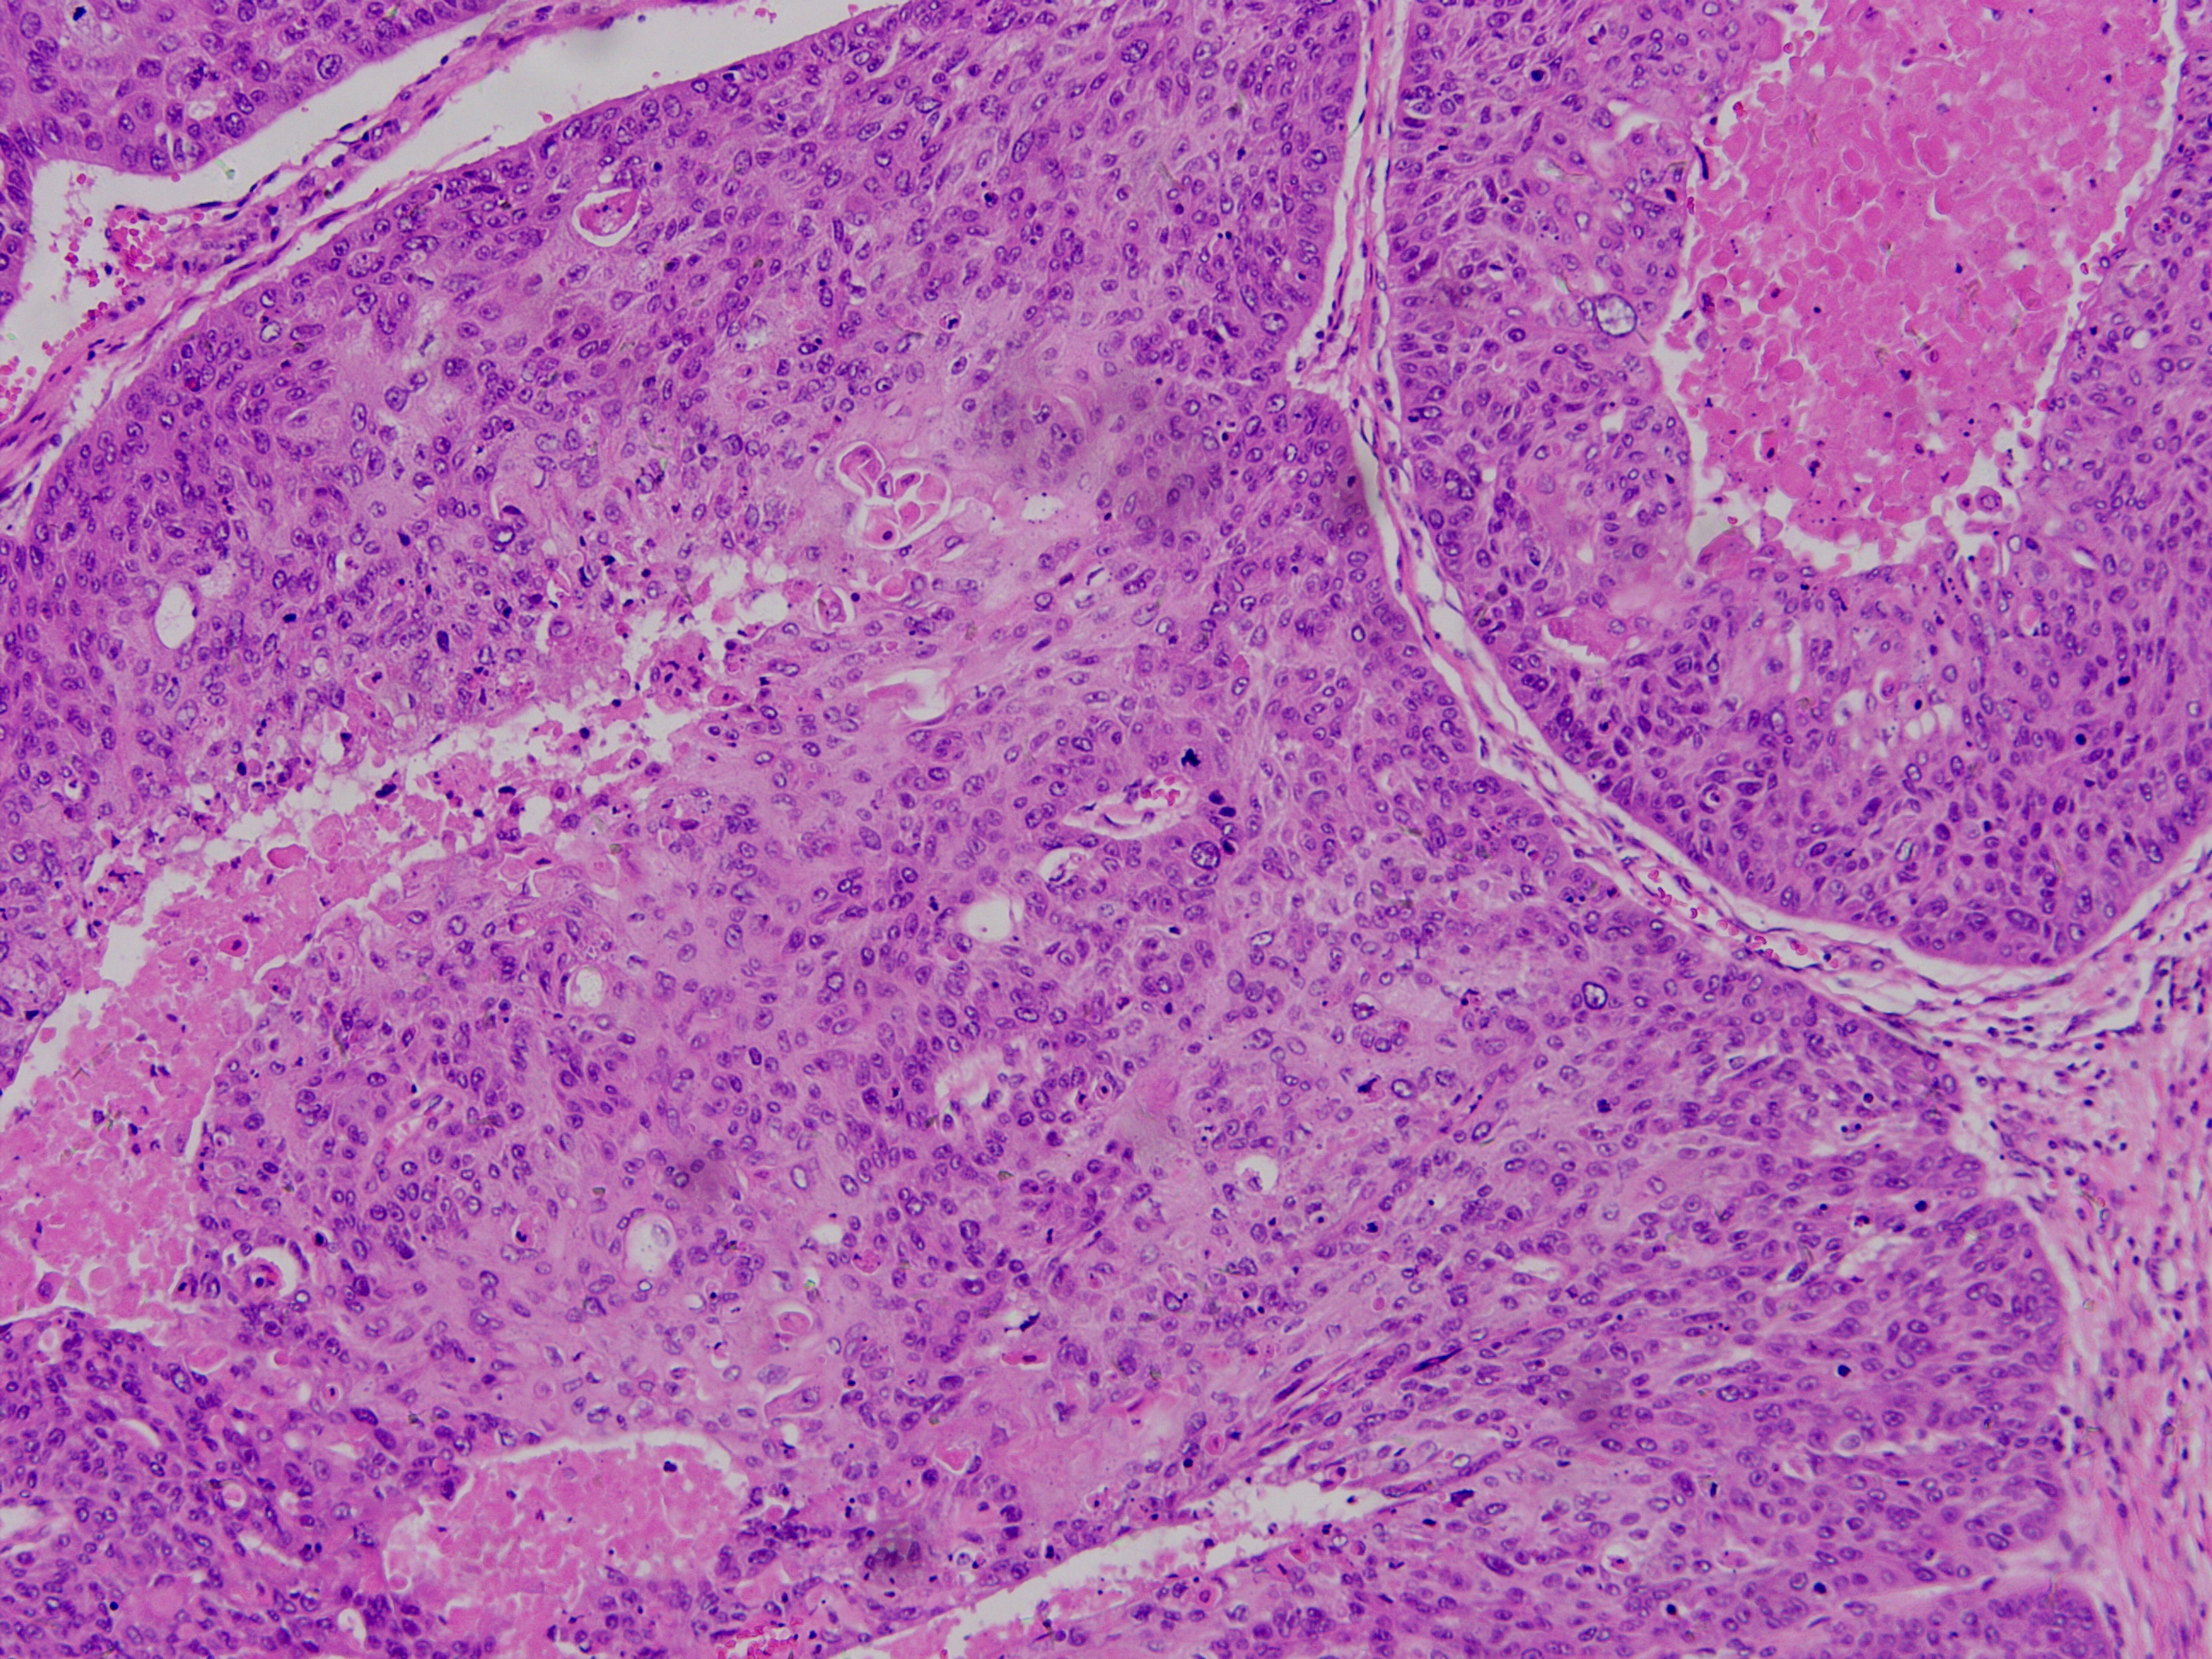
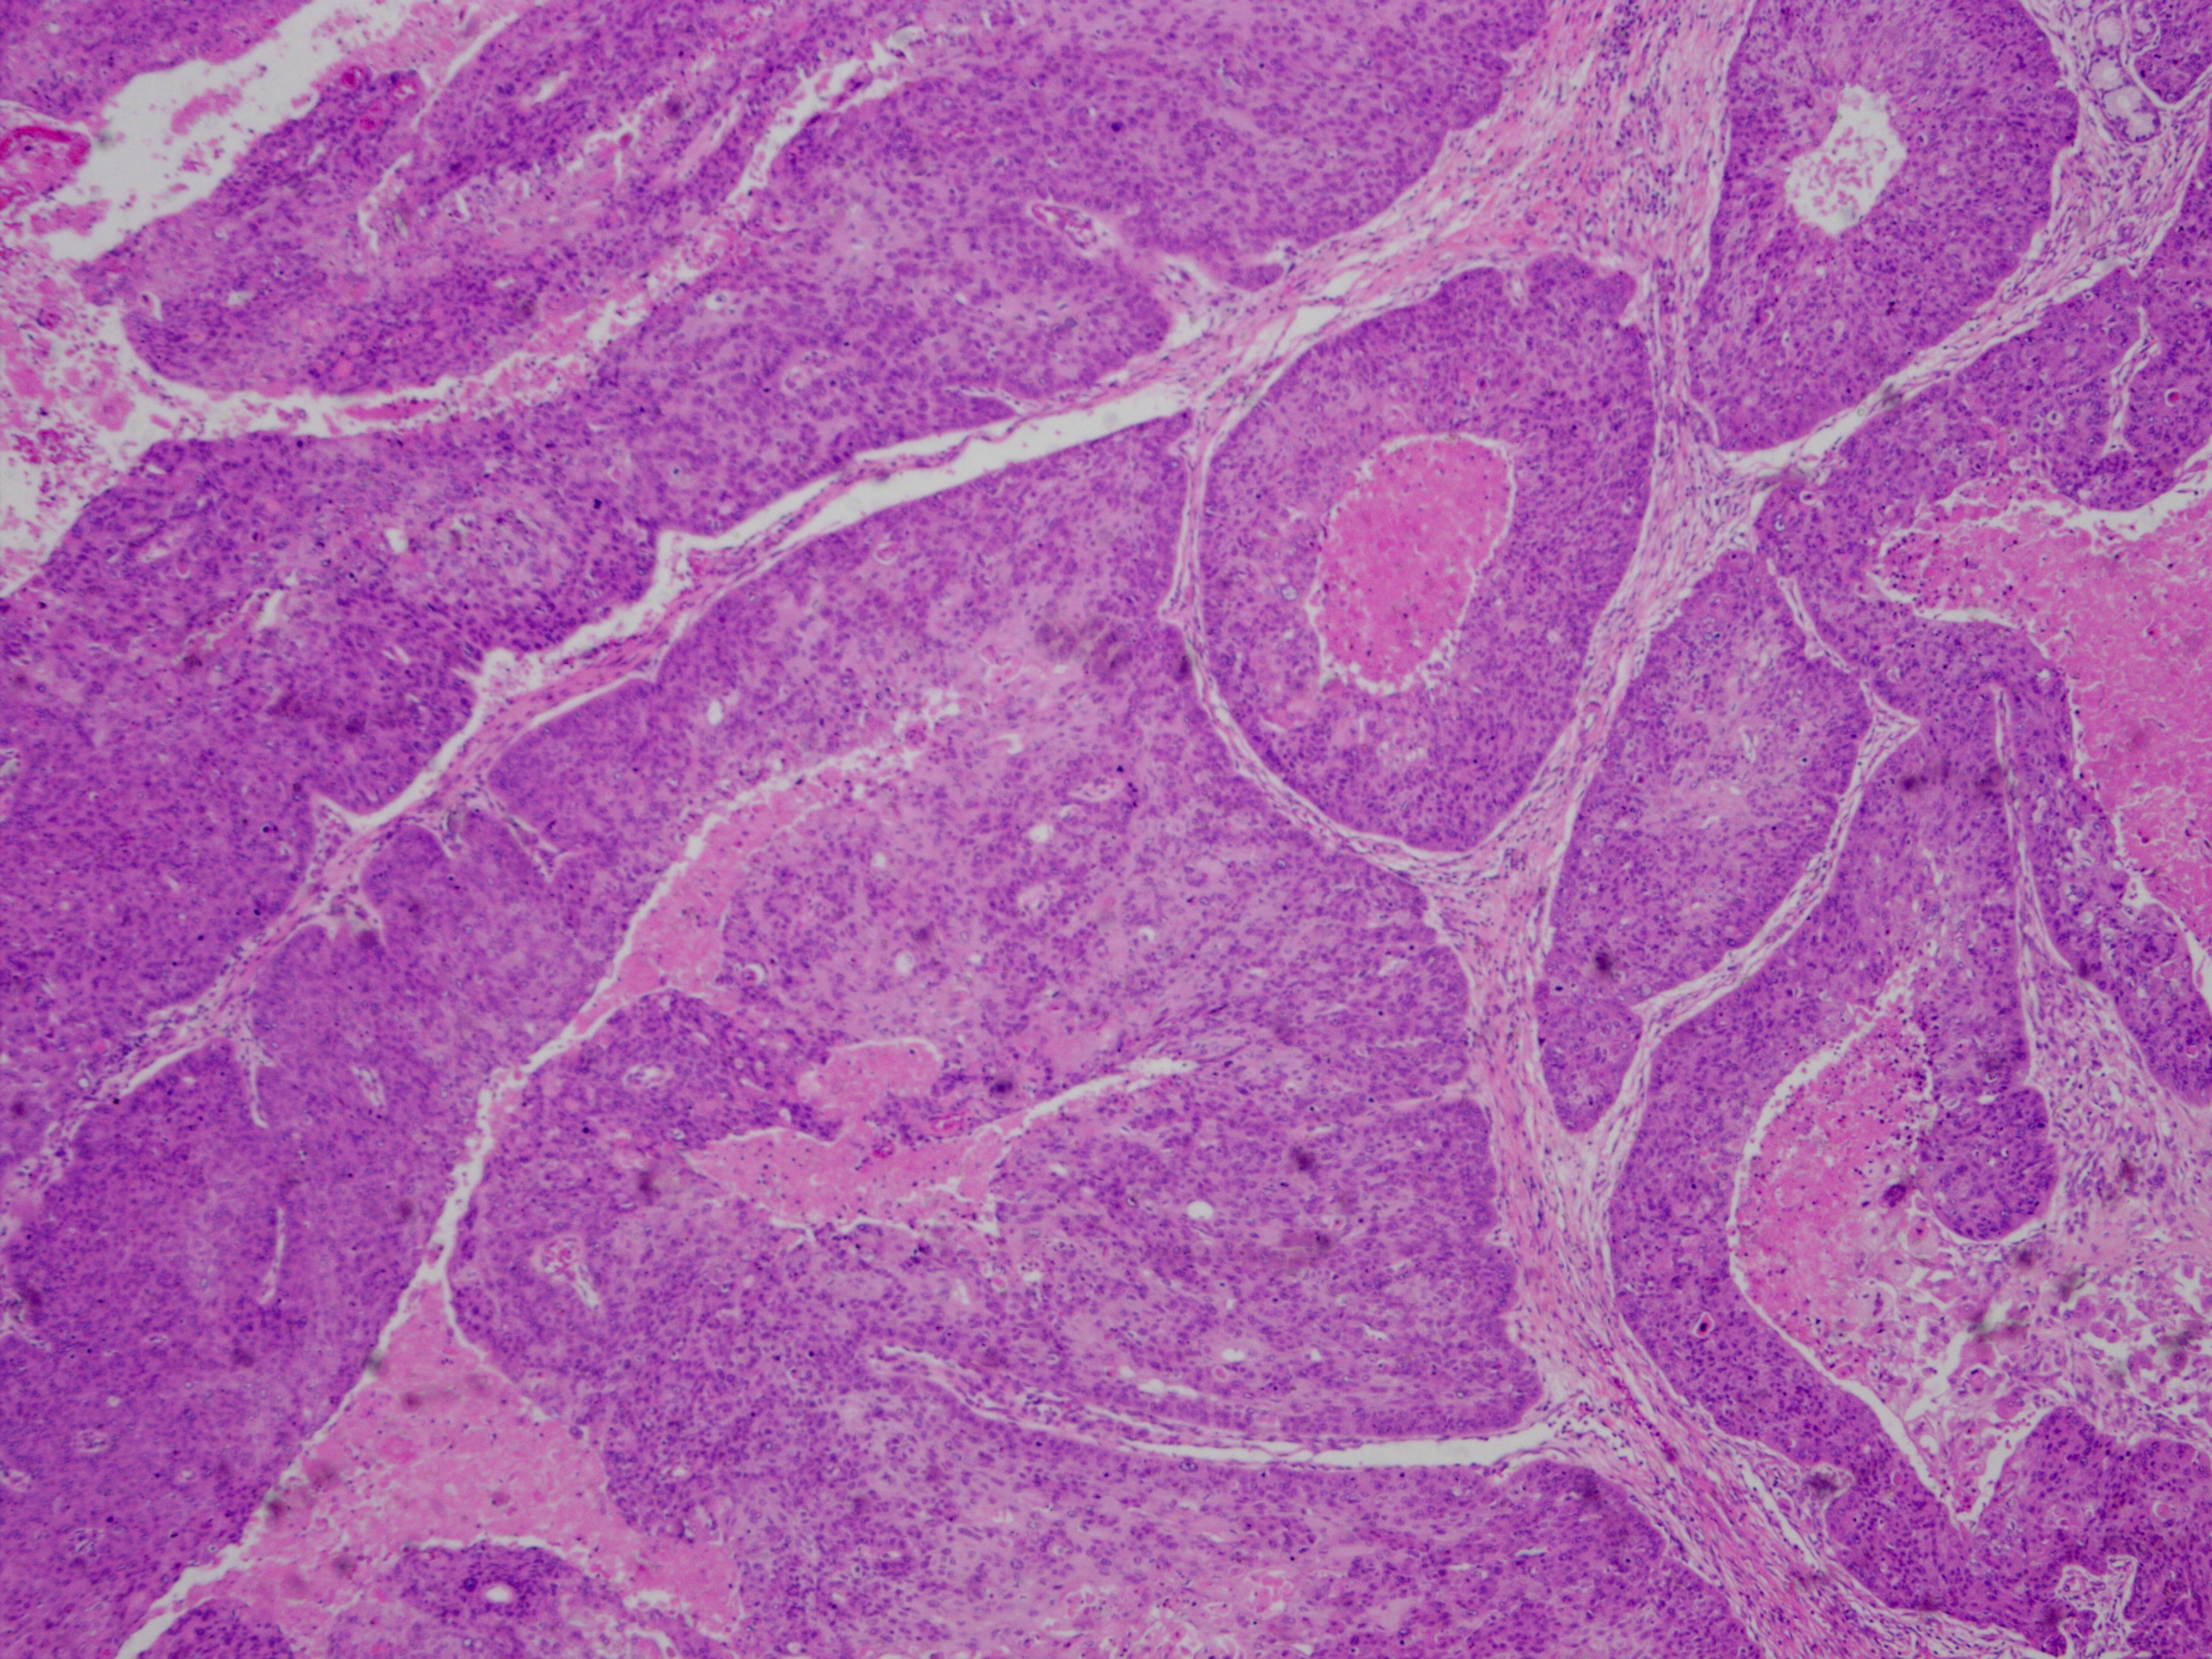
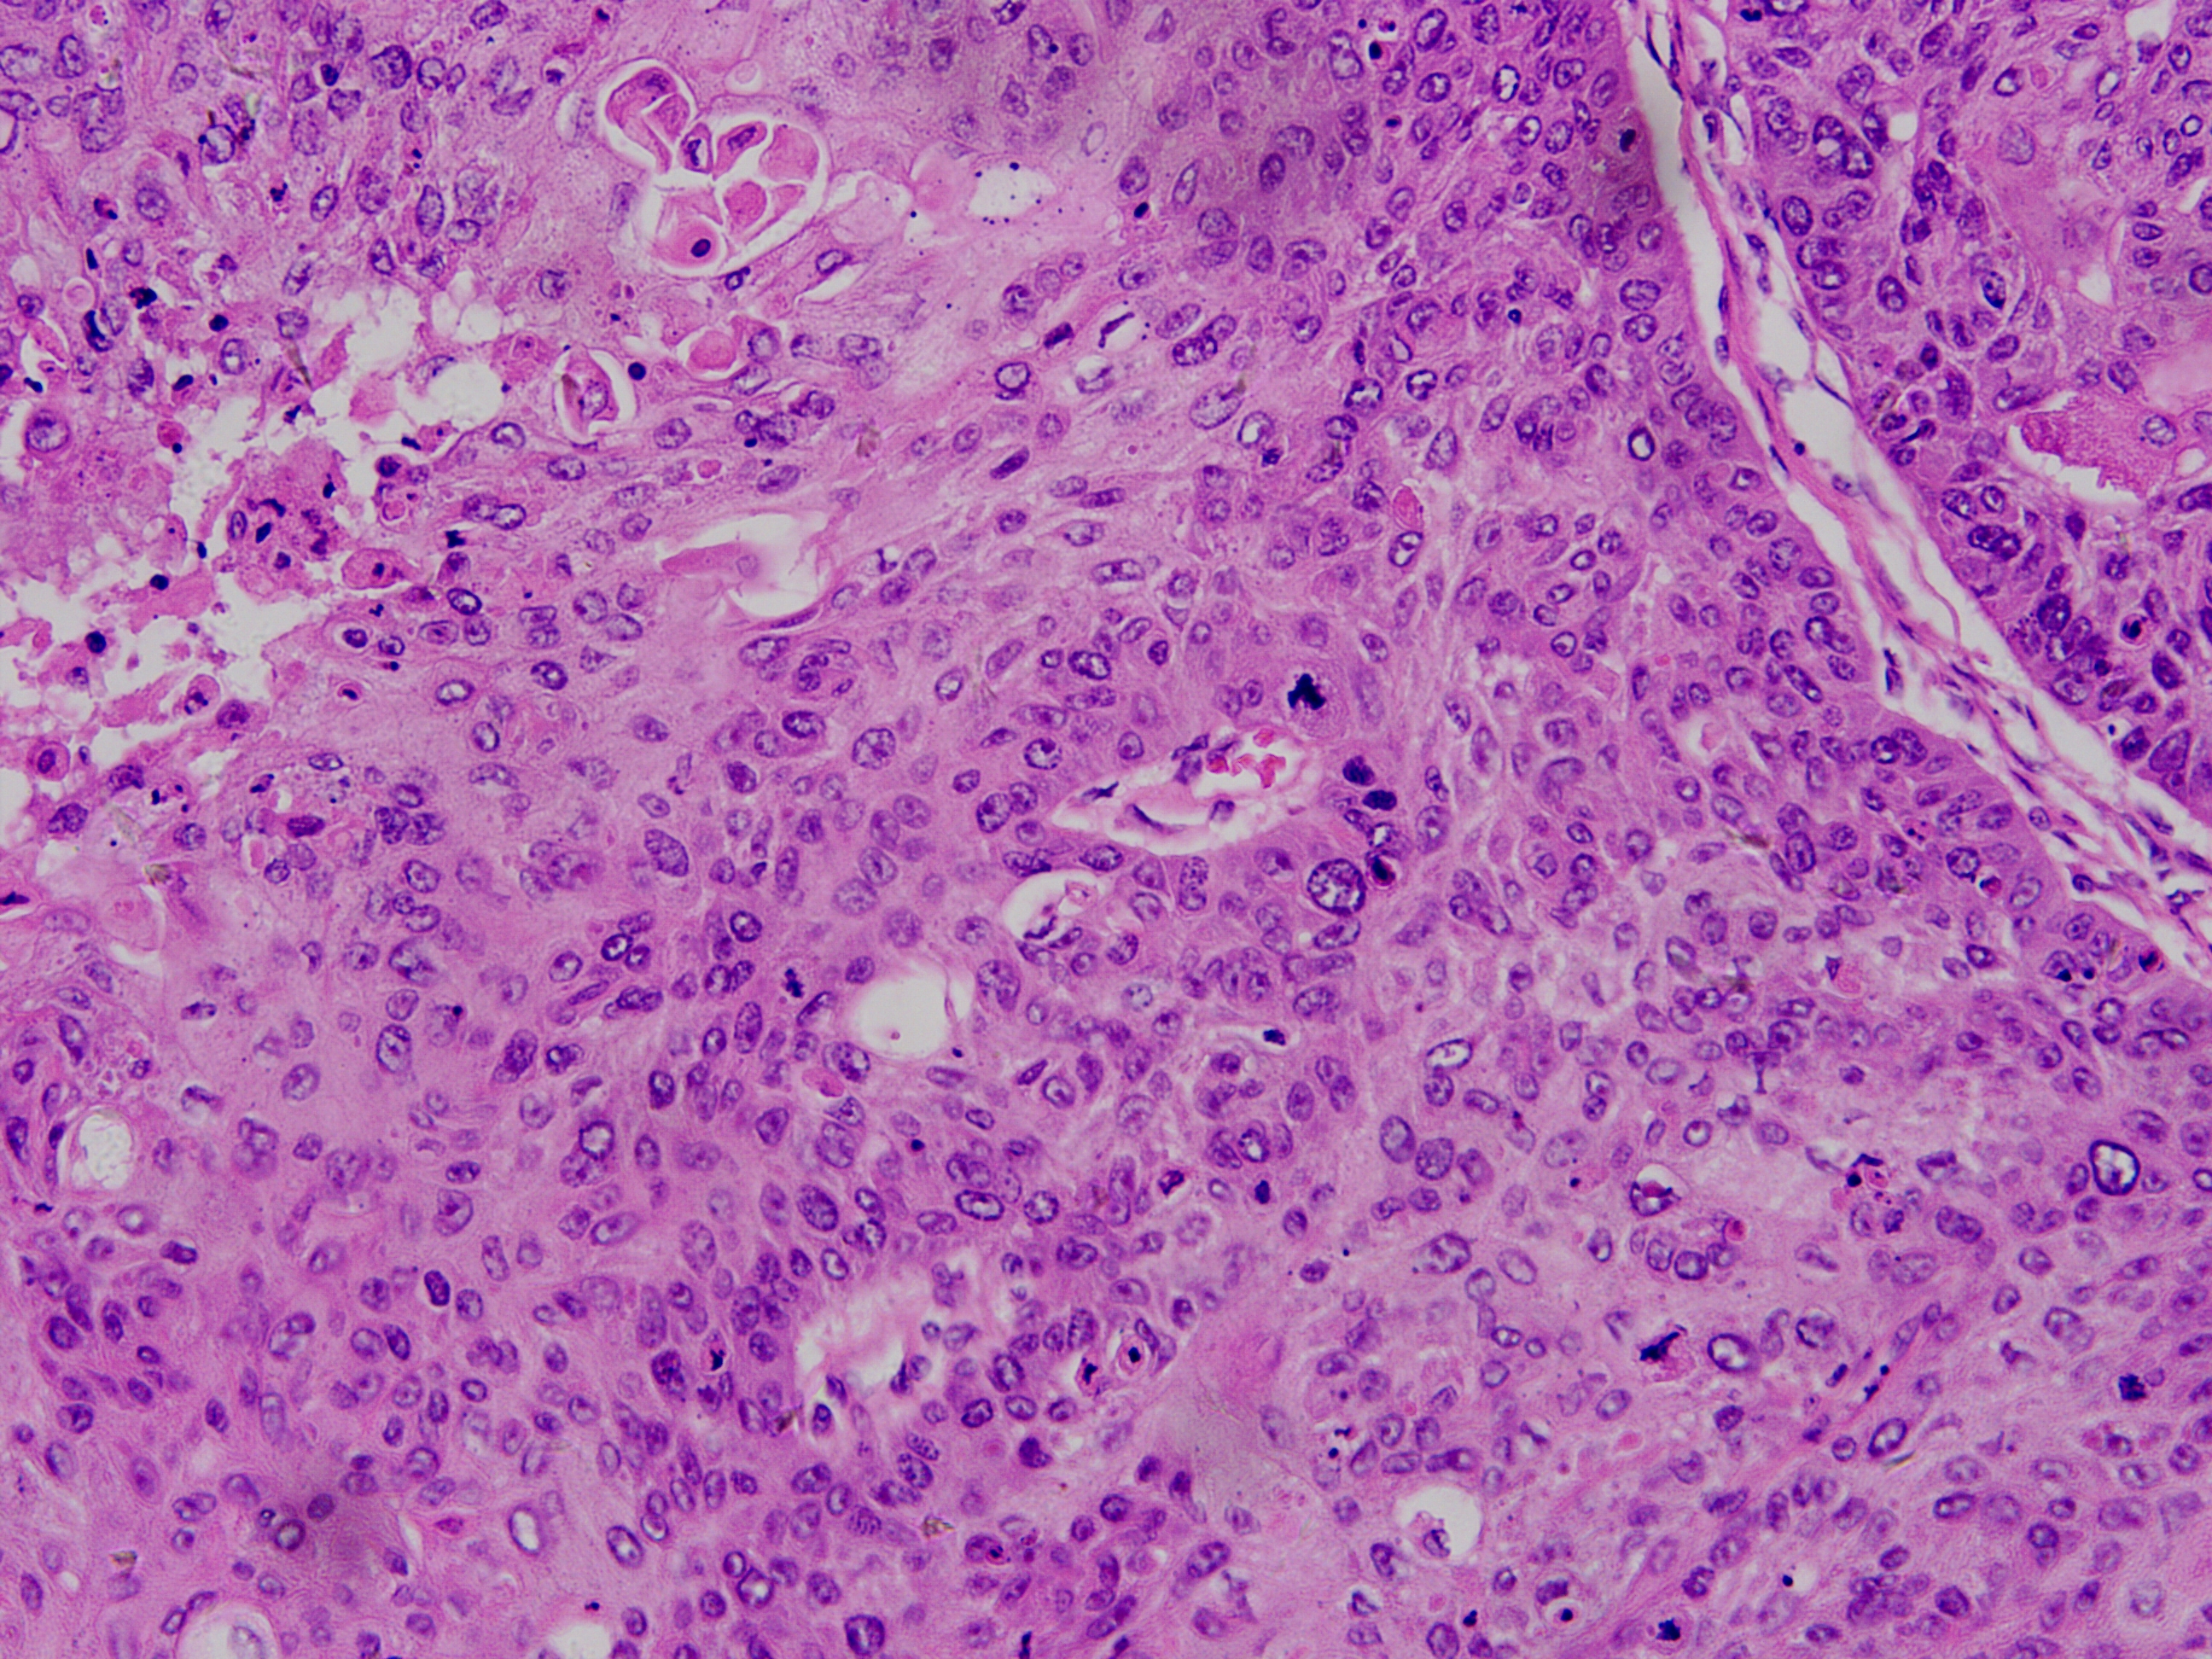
Light microscopy, hematoxylin and eosin stain, tissue from the floor of the mouth. In view is the tumor core at ×100, ×40 and ×200, in that order.
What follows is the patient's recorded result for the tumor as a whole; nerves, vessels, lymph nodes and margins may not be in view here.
Pathology gave a diagnosis of moderately differentiated oral squamous cell carcinoma. The record notes vascular invasion and lymph node metastasis. The record does not list perineural invasion. The record gives the surgical margin as clear of tumor.